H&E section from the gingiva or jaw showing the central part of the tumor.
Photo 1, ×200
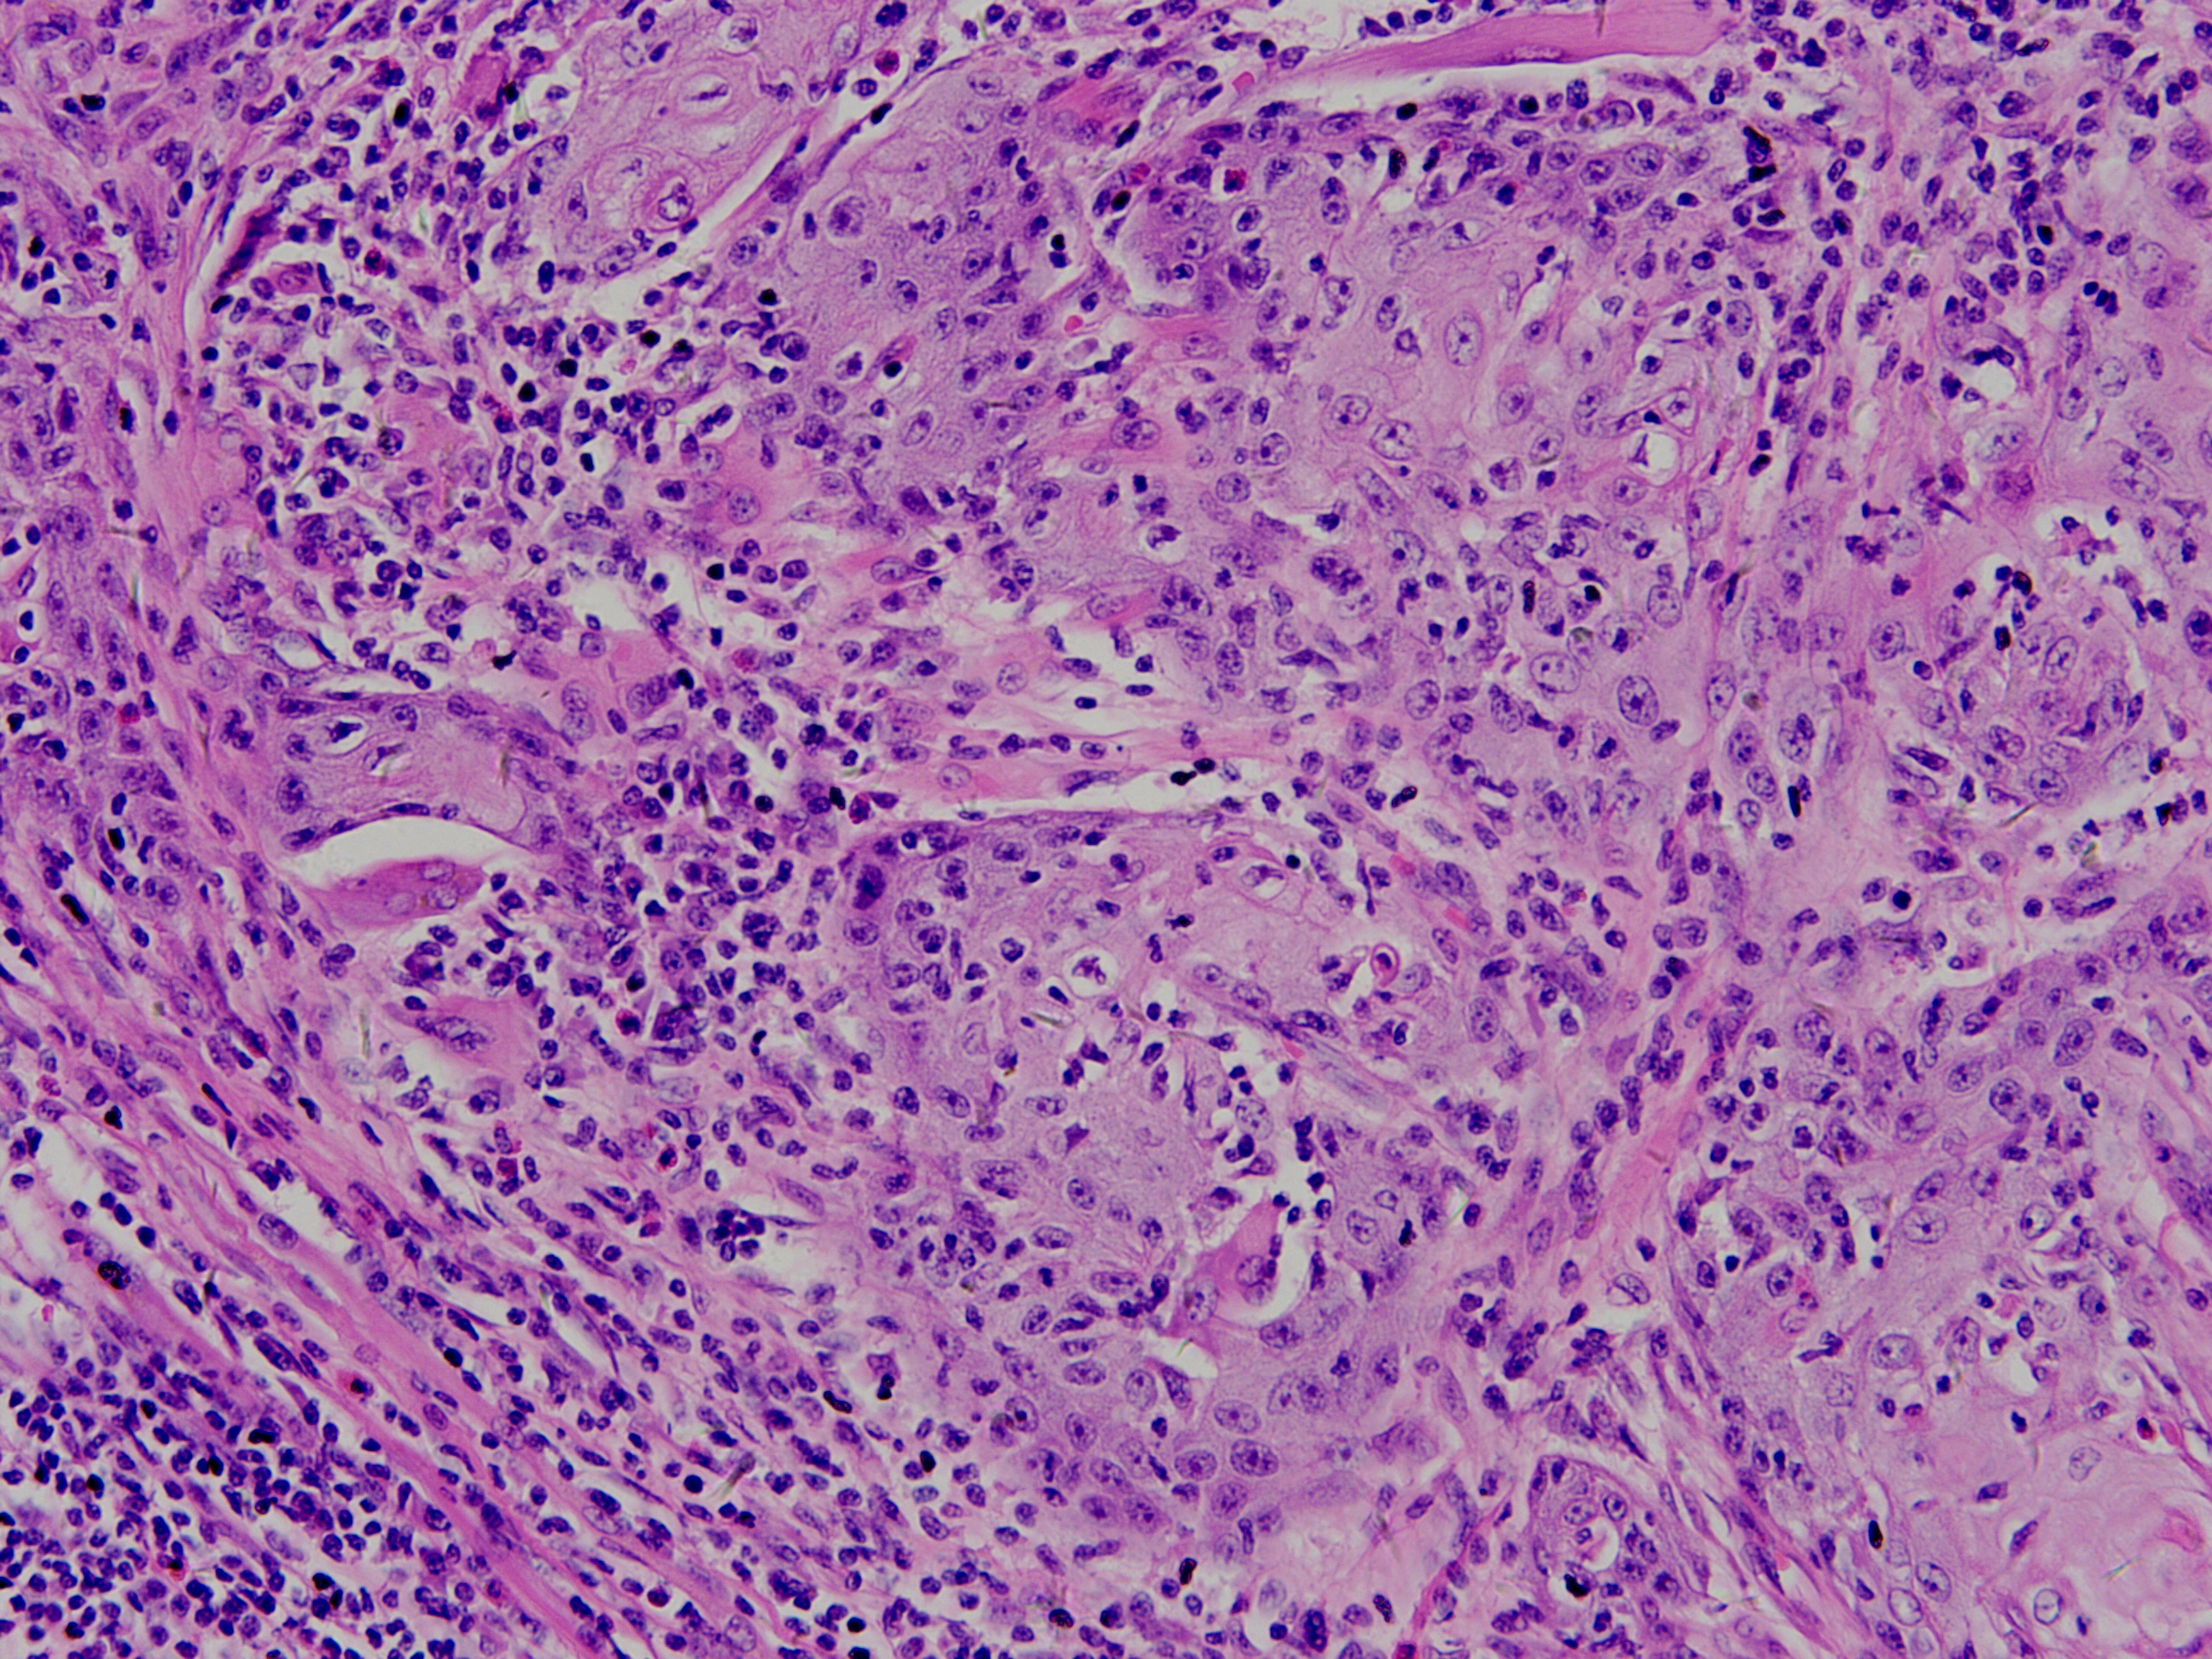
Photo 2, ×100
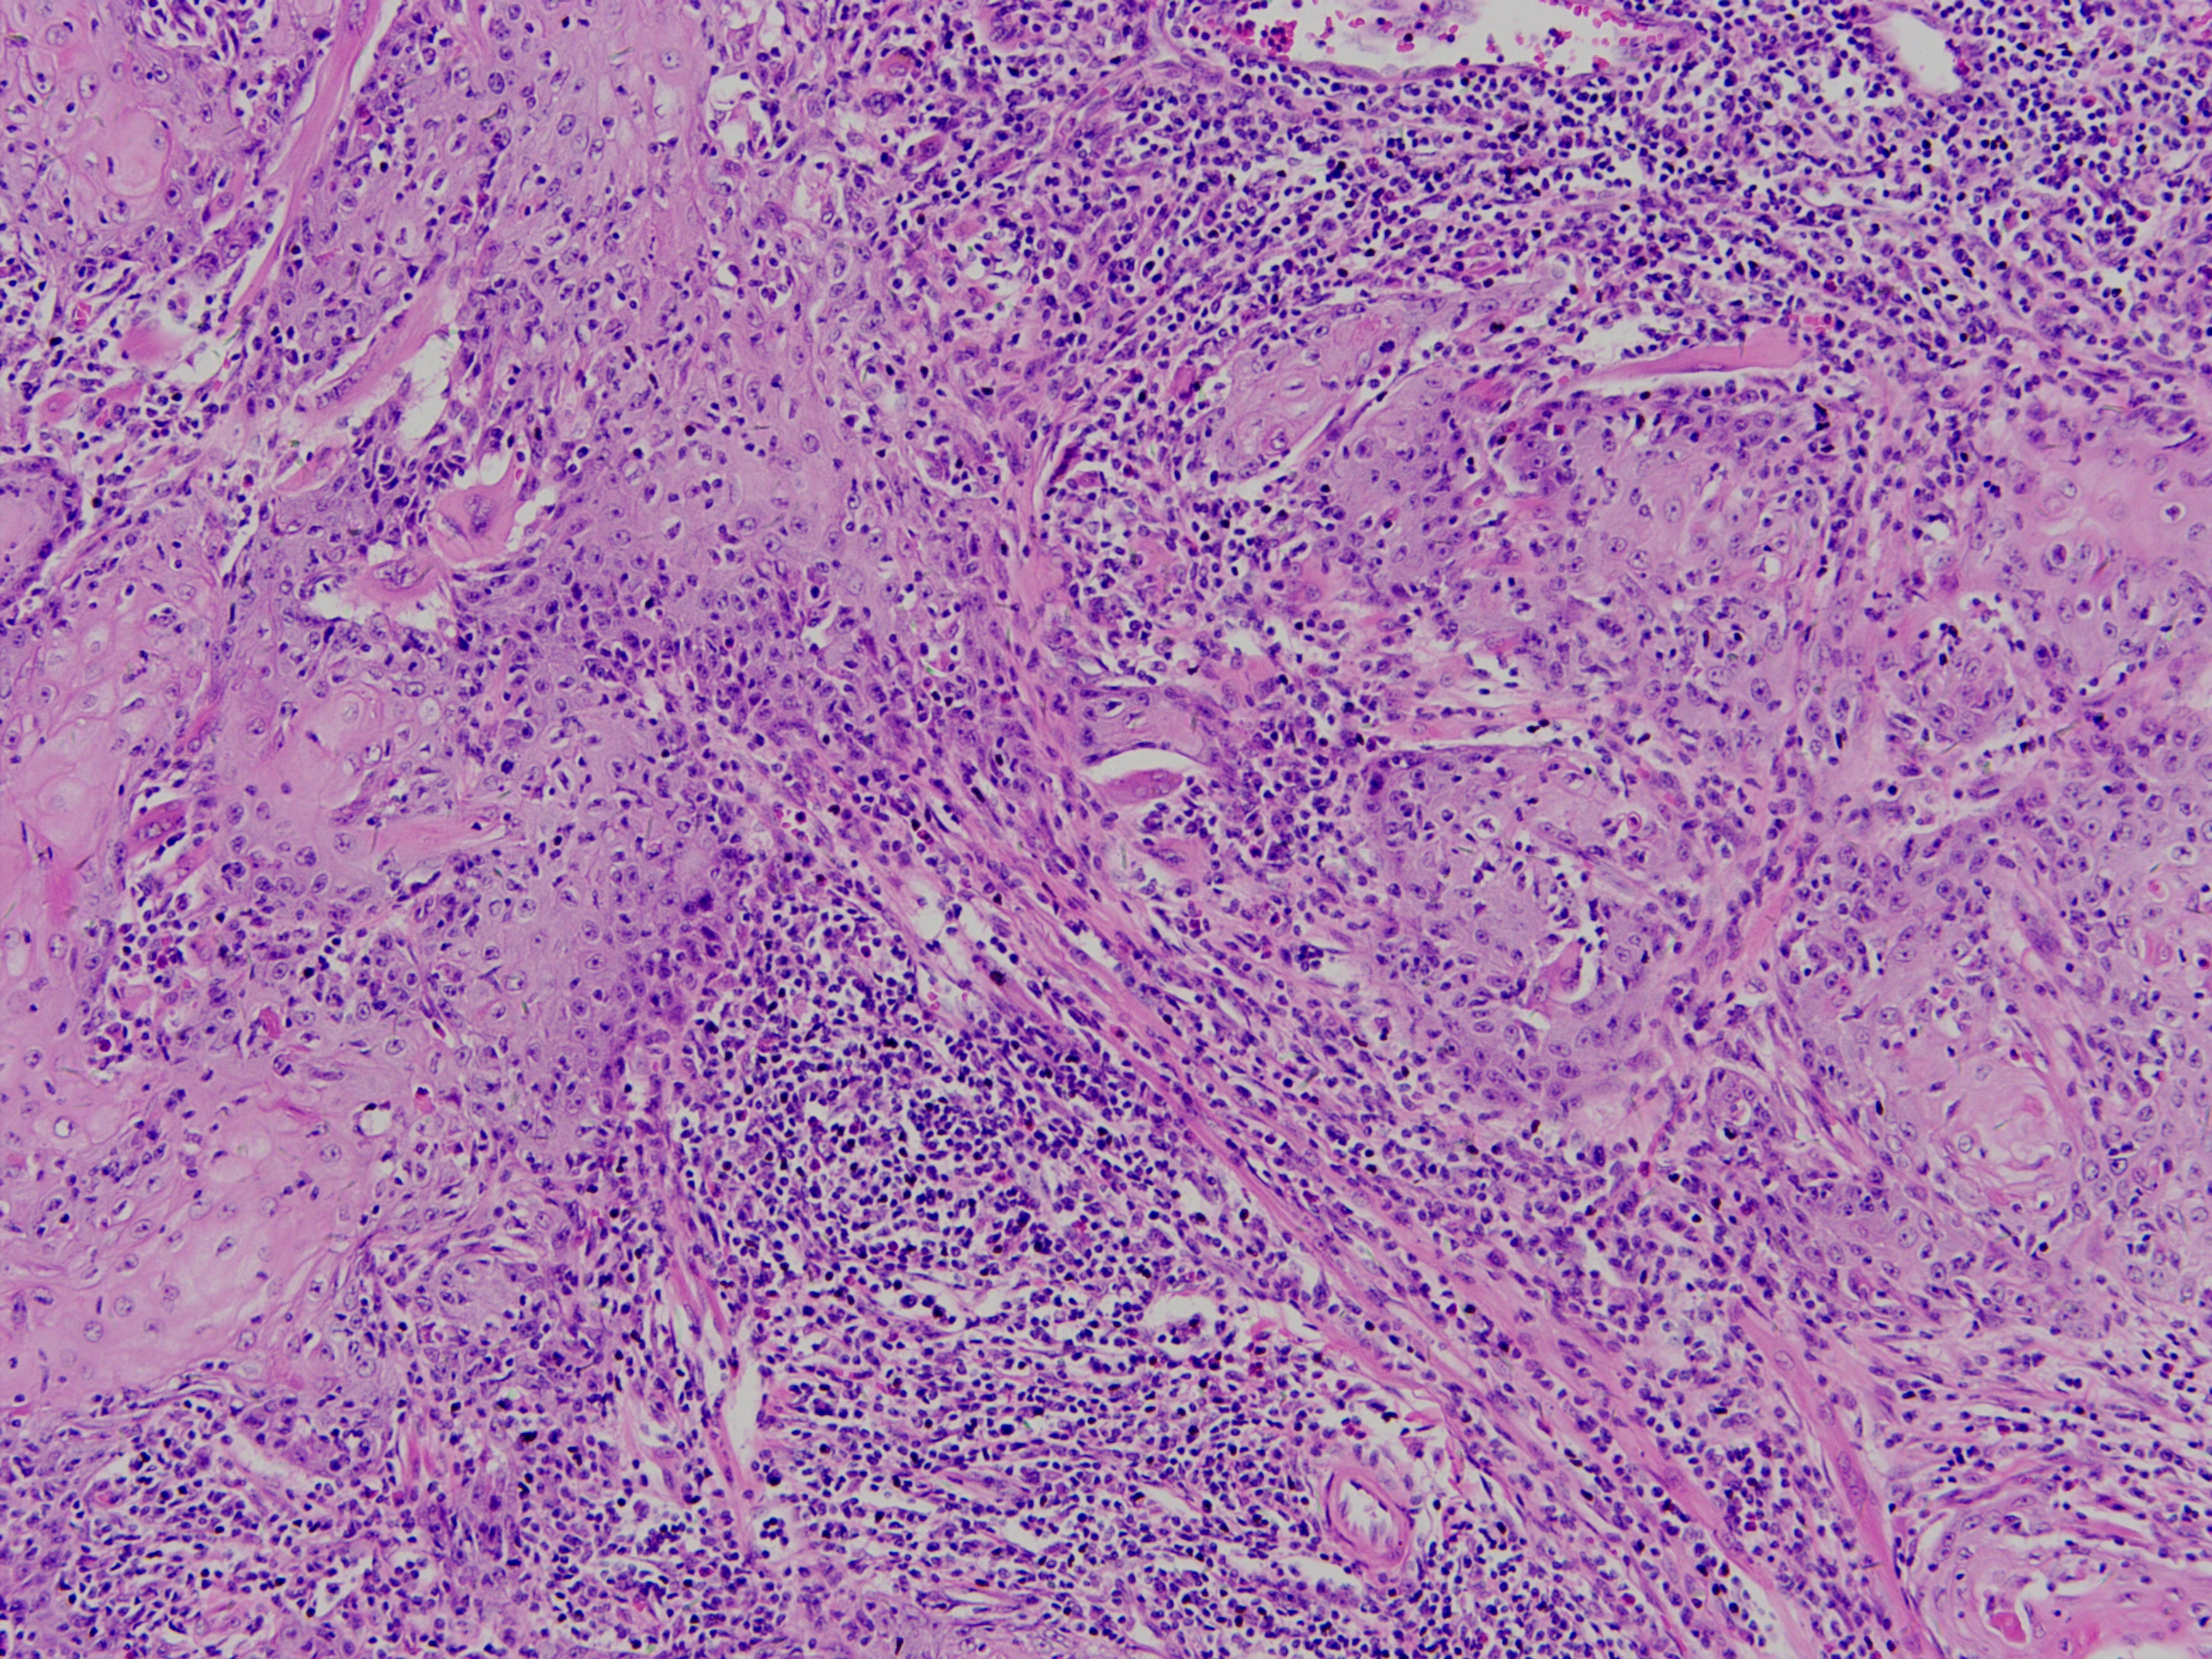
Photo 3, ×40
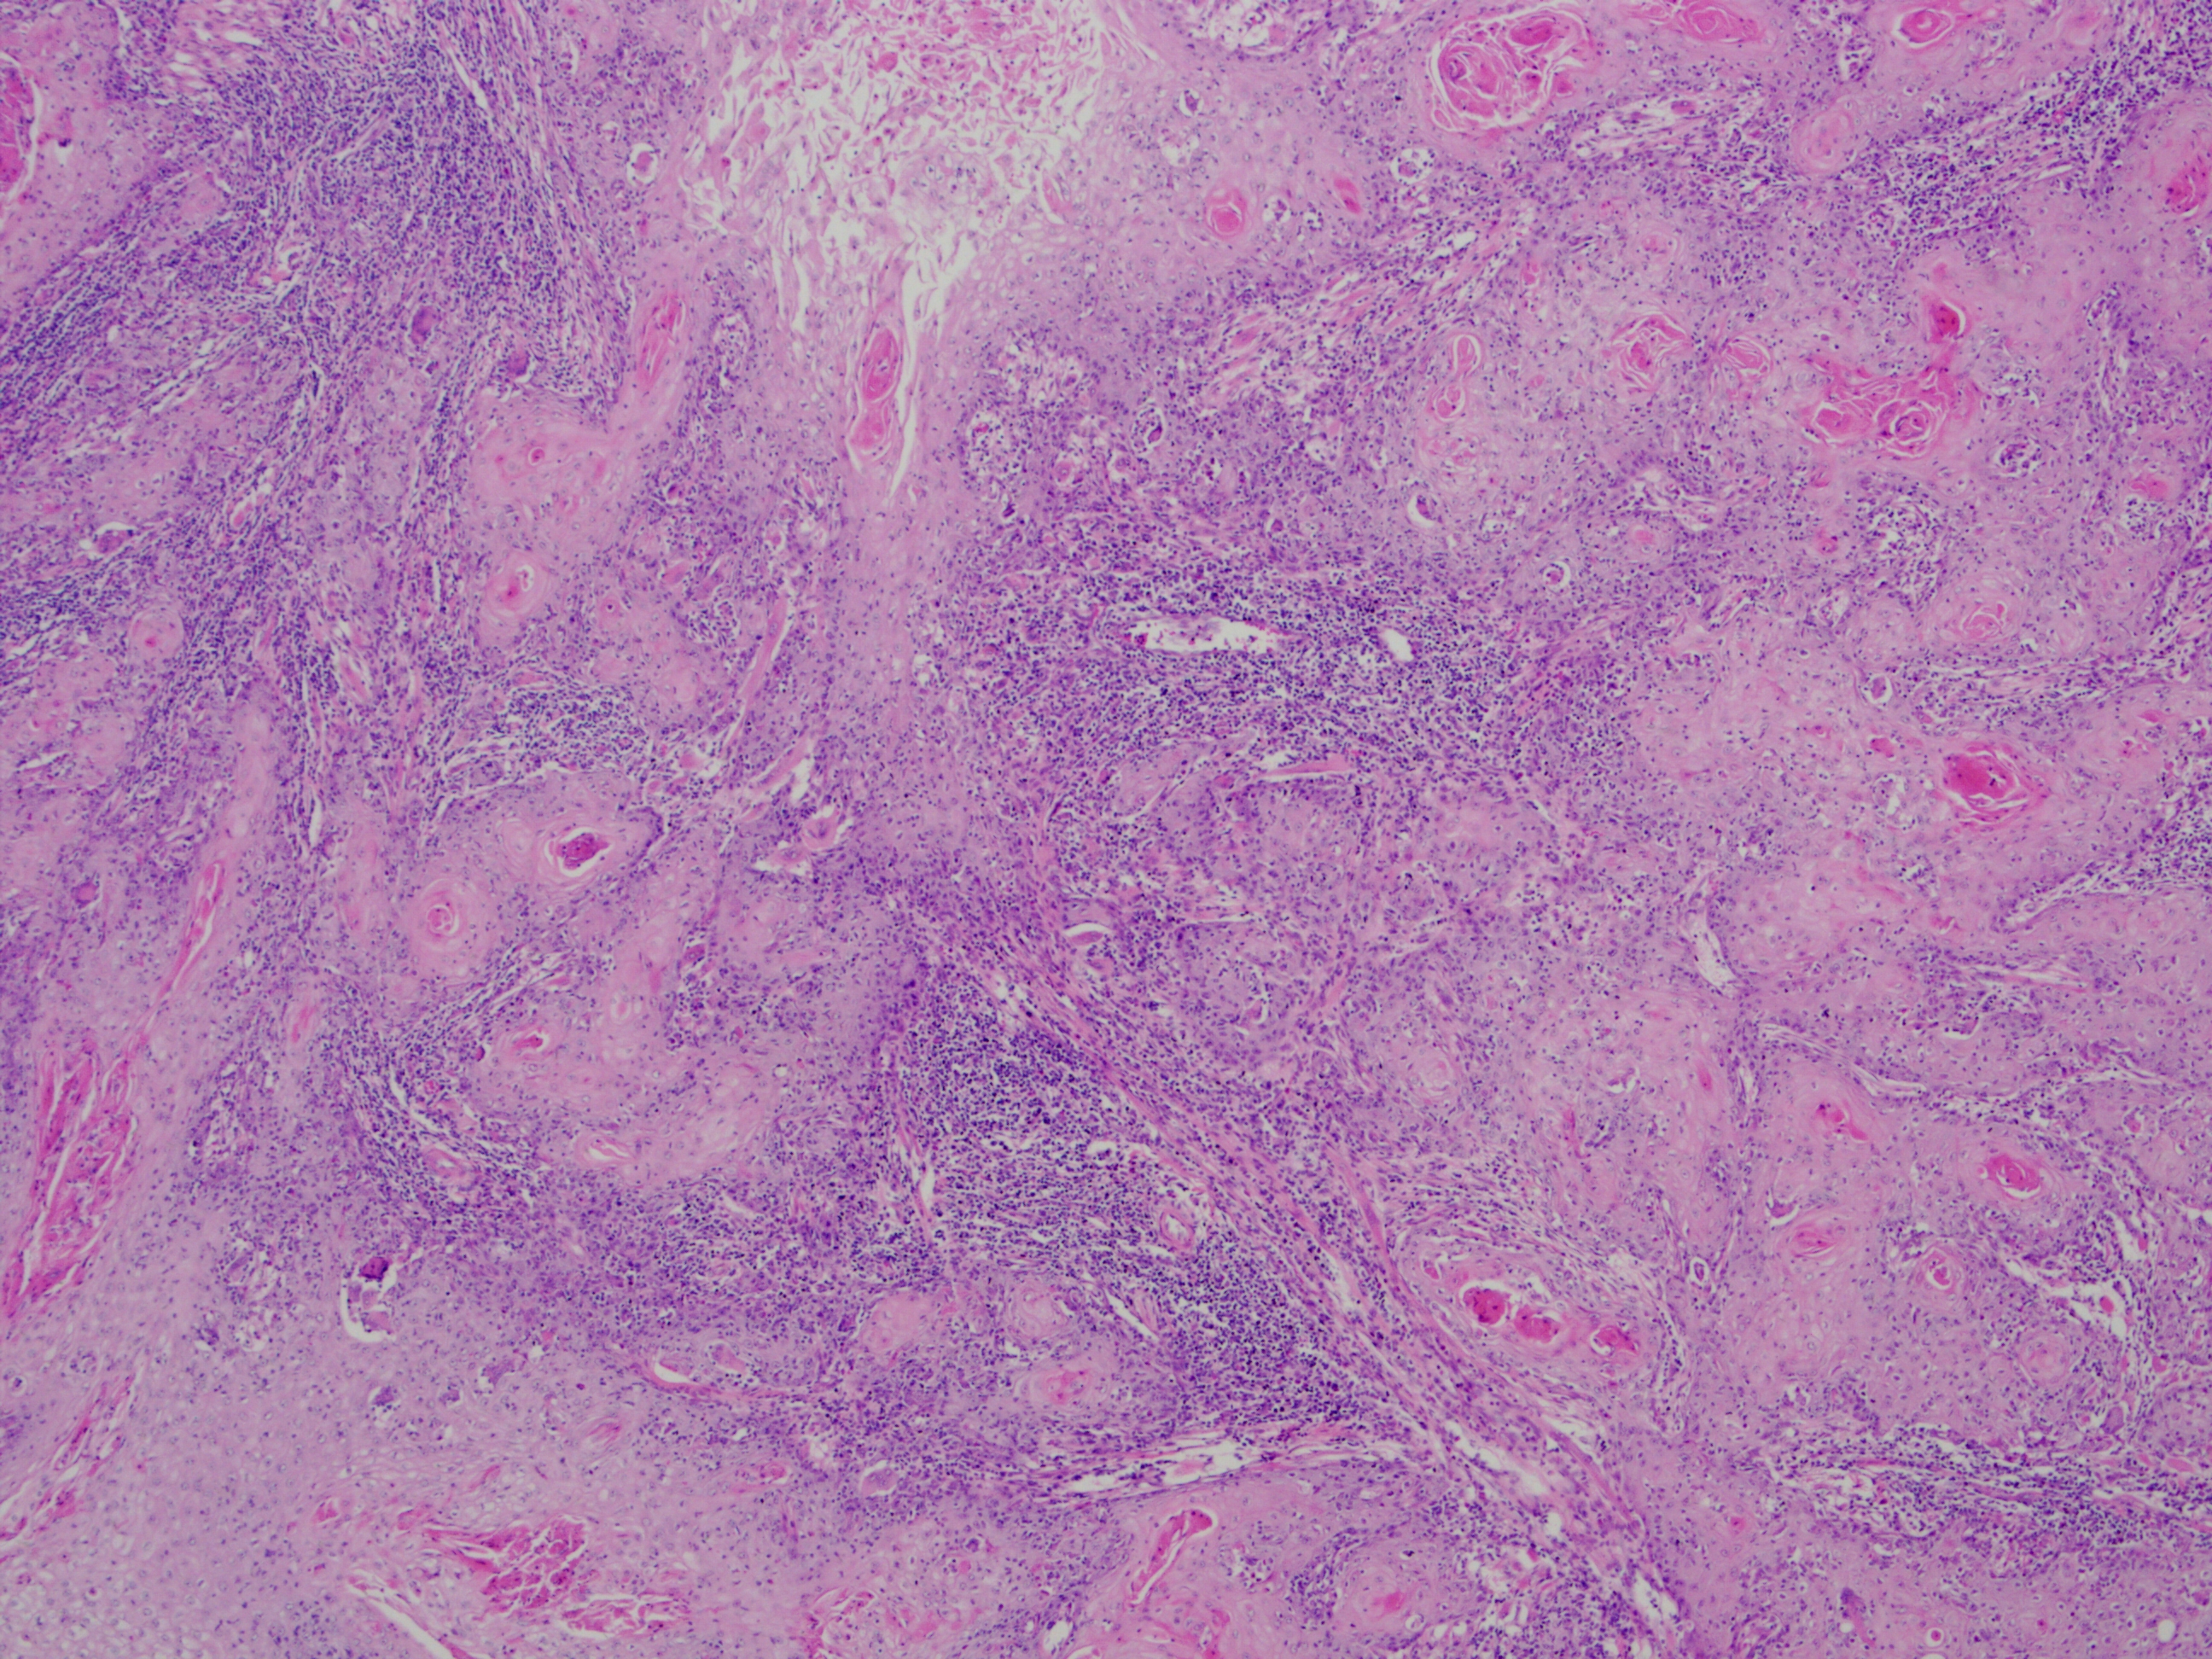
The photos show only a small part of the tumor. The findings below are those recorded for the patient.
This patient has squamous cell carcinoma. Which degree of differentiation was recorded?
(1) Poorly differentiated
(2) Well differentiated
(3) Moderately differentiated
Moderately differentiated (option 3).
There is no record of vascular invasion, perineural invasion or regional lymph node metastasis. The resection margin was clear of tumor.